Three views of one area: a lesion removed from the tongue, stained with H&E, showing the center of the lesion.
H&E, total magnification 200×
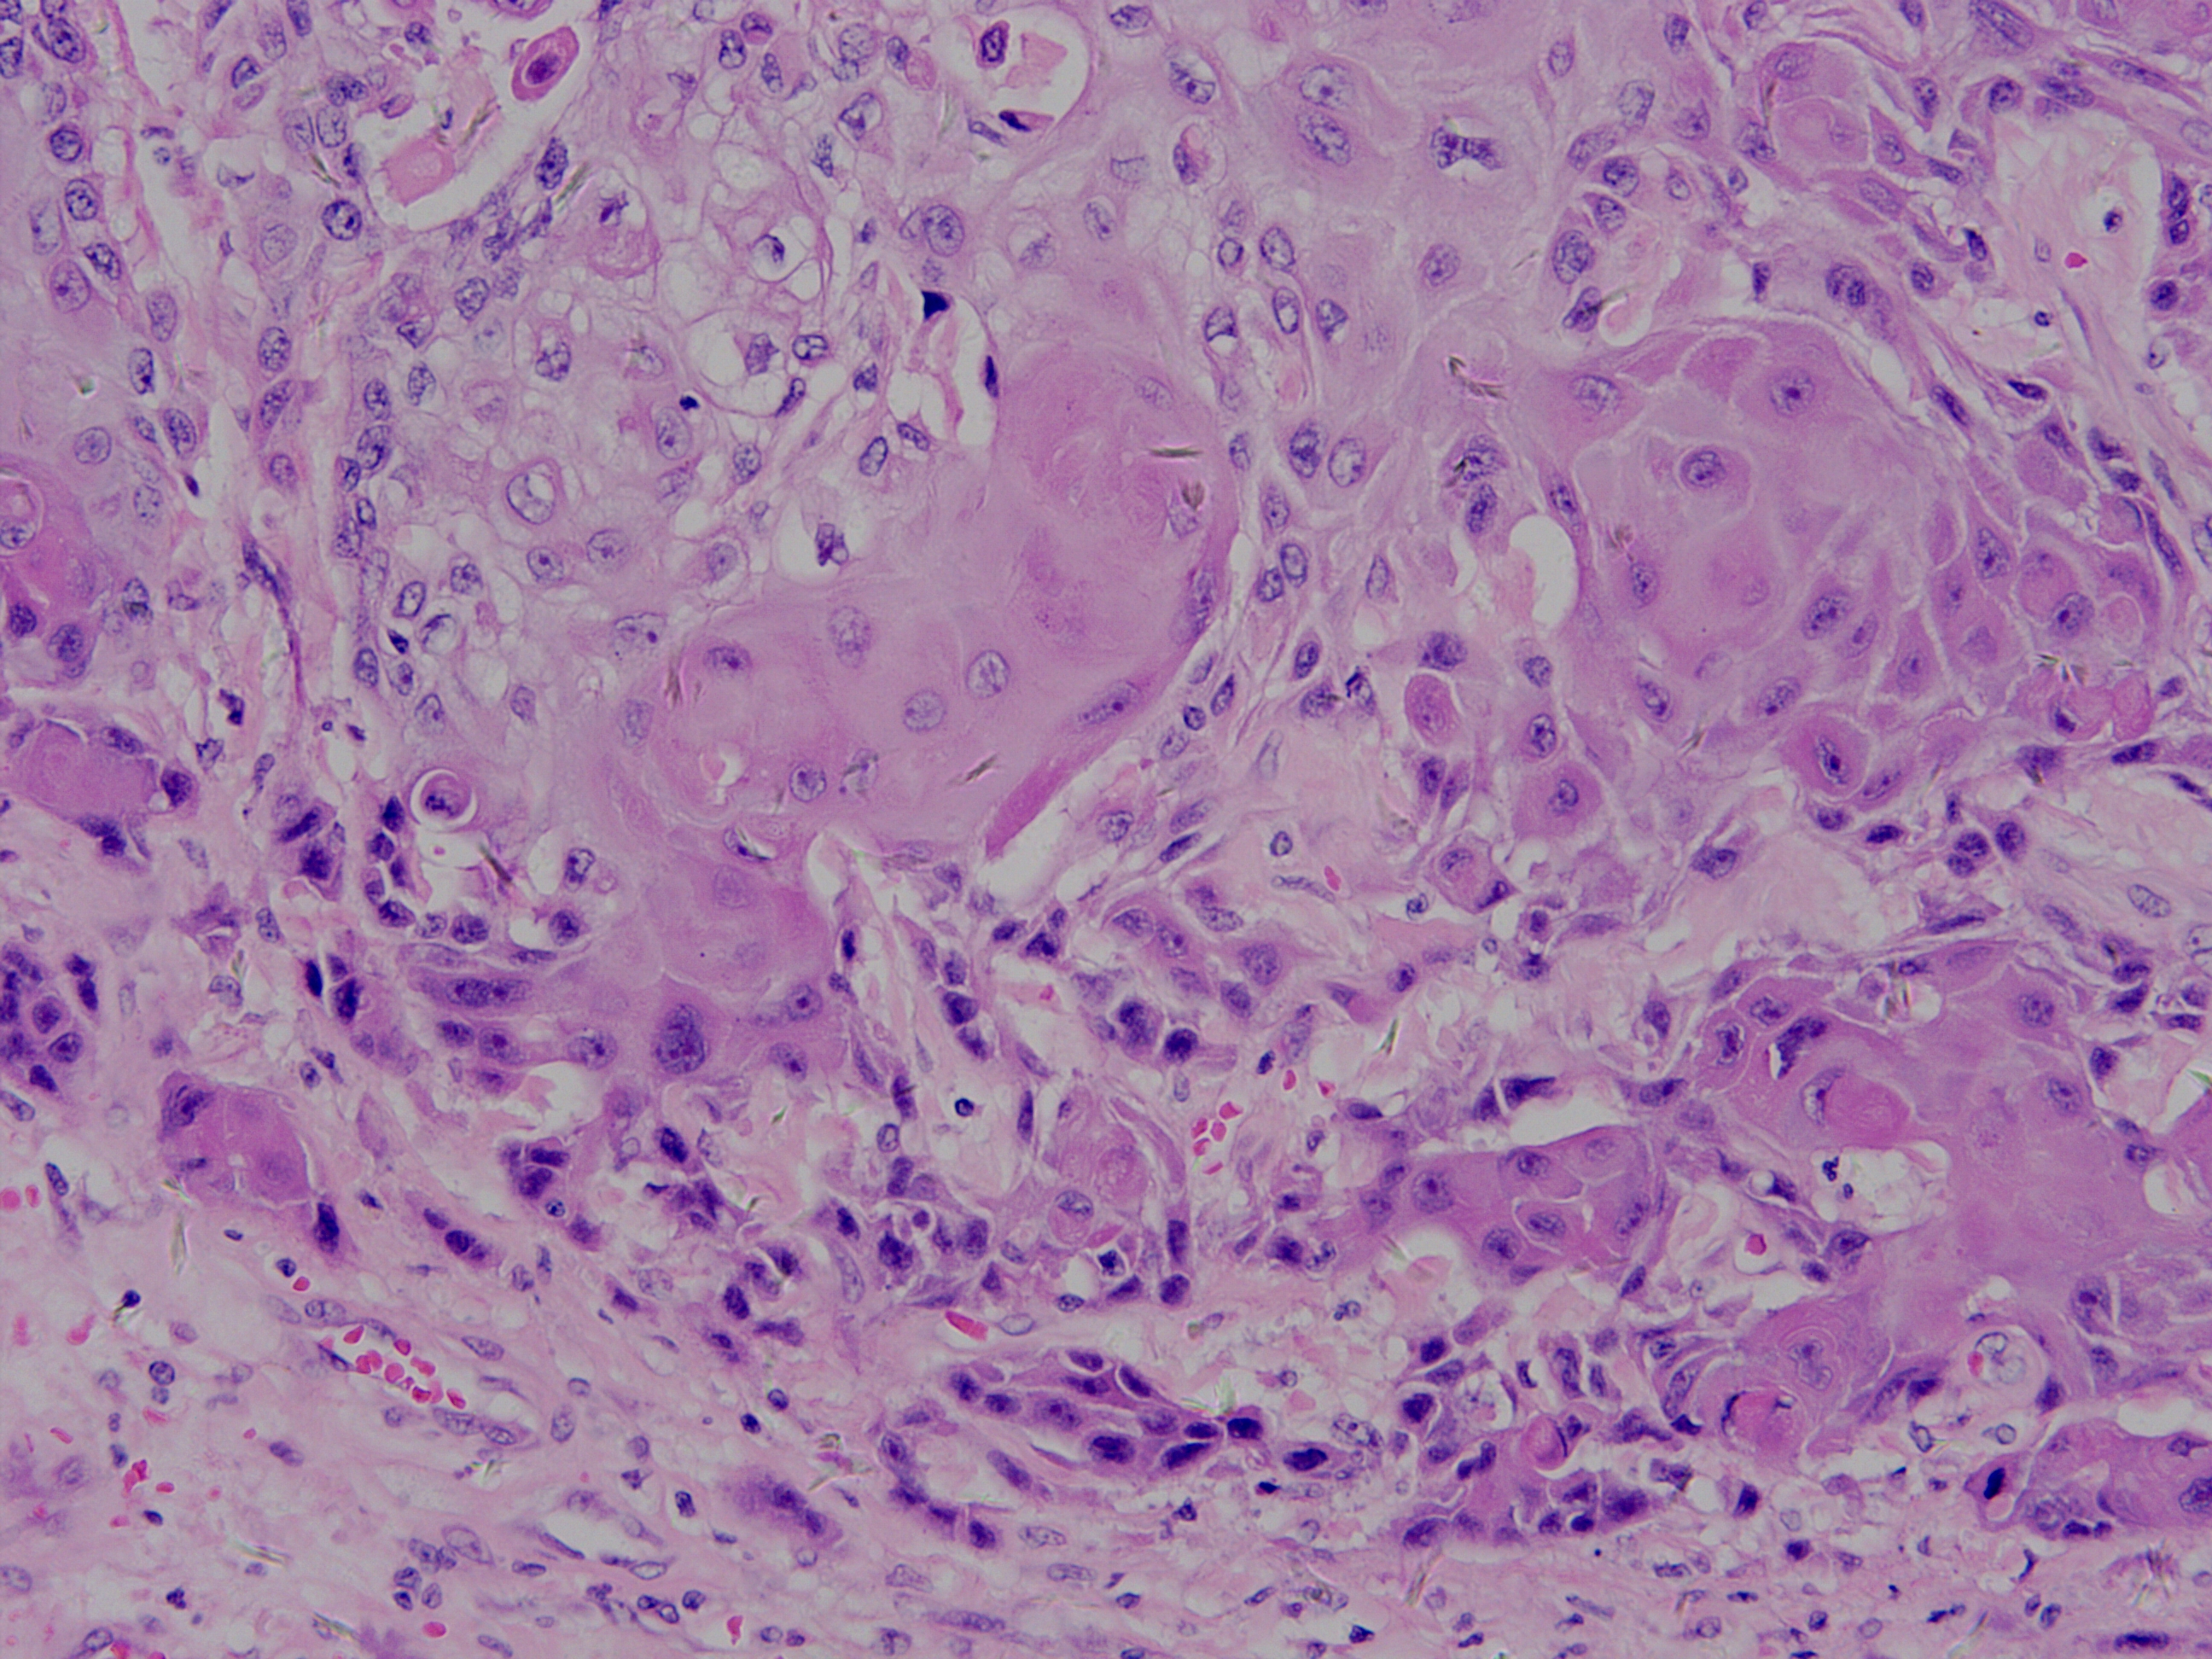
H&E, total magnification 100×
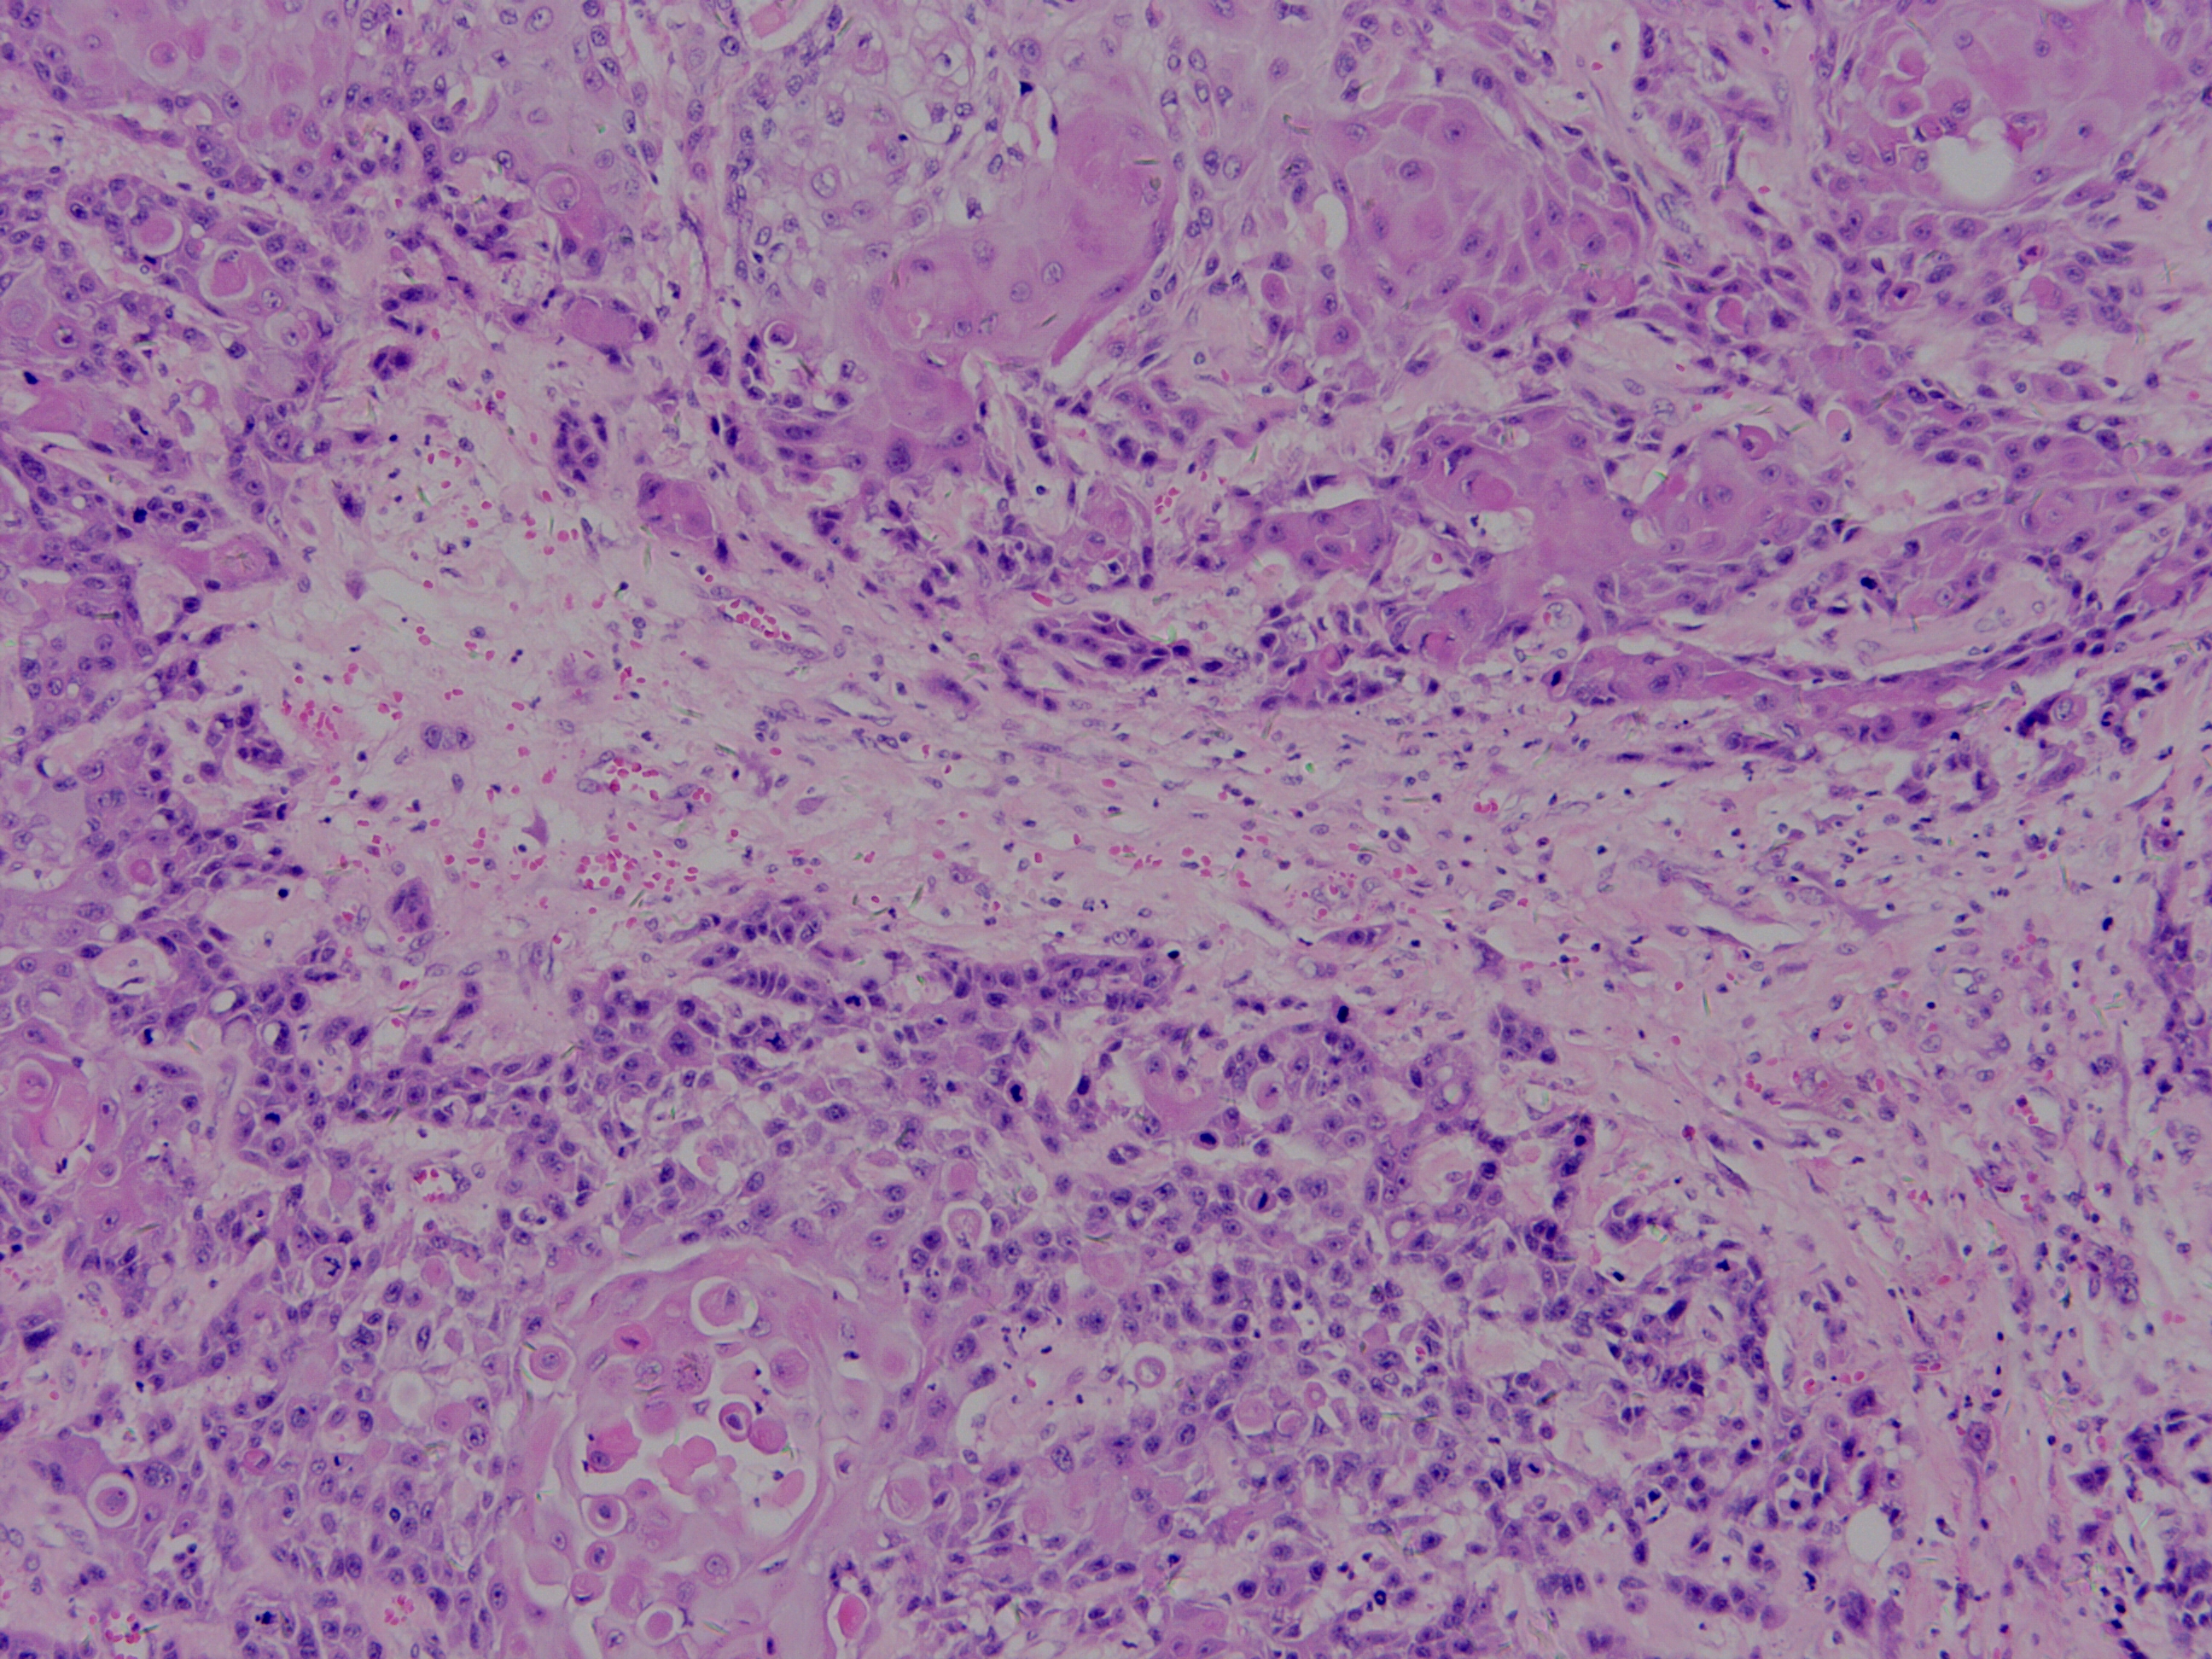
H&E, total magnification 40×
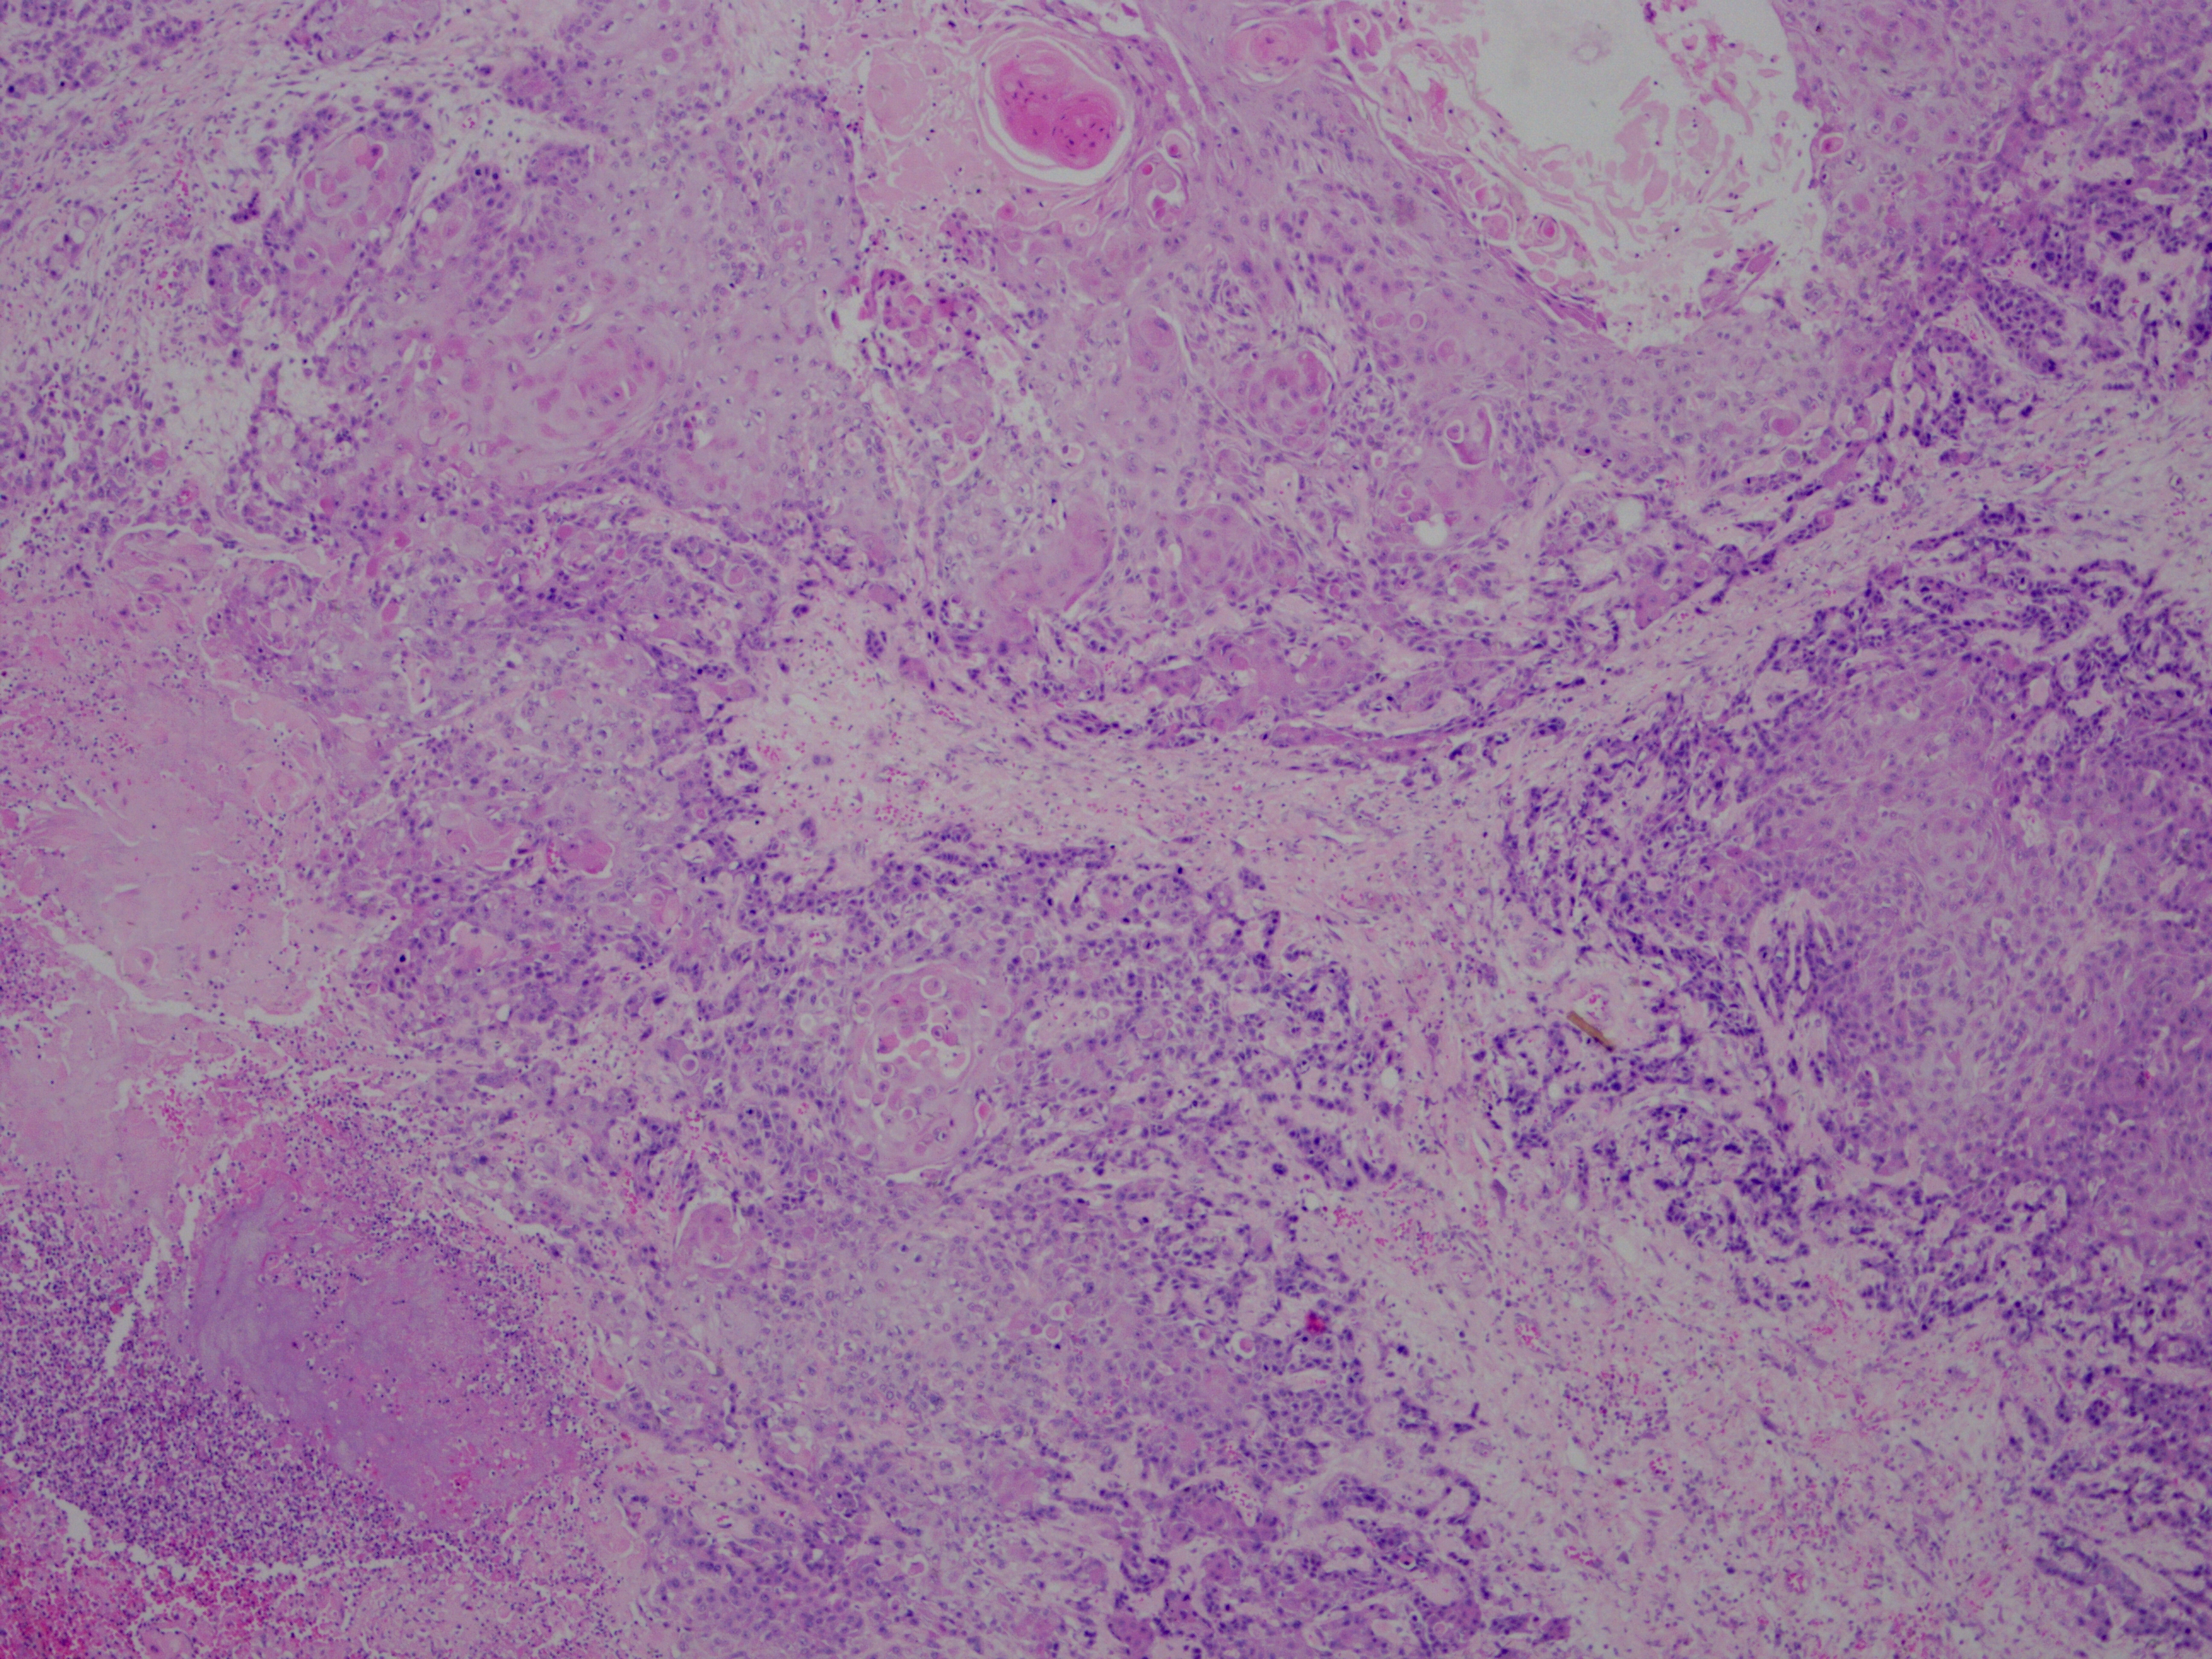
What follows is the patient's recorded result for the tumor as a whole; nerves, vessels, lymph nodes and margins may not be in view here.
Diagnosis: squamous cell carcinoma
Histologic grade: moderately differentiated
Intravascular tumor emboli: present
Perineural invasion: not recorded
Regional lymph node metastasis: not recorded
Surgical margin: negative